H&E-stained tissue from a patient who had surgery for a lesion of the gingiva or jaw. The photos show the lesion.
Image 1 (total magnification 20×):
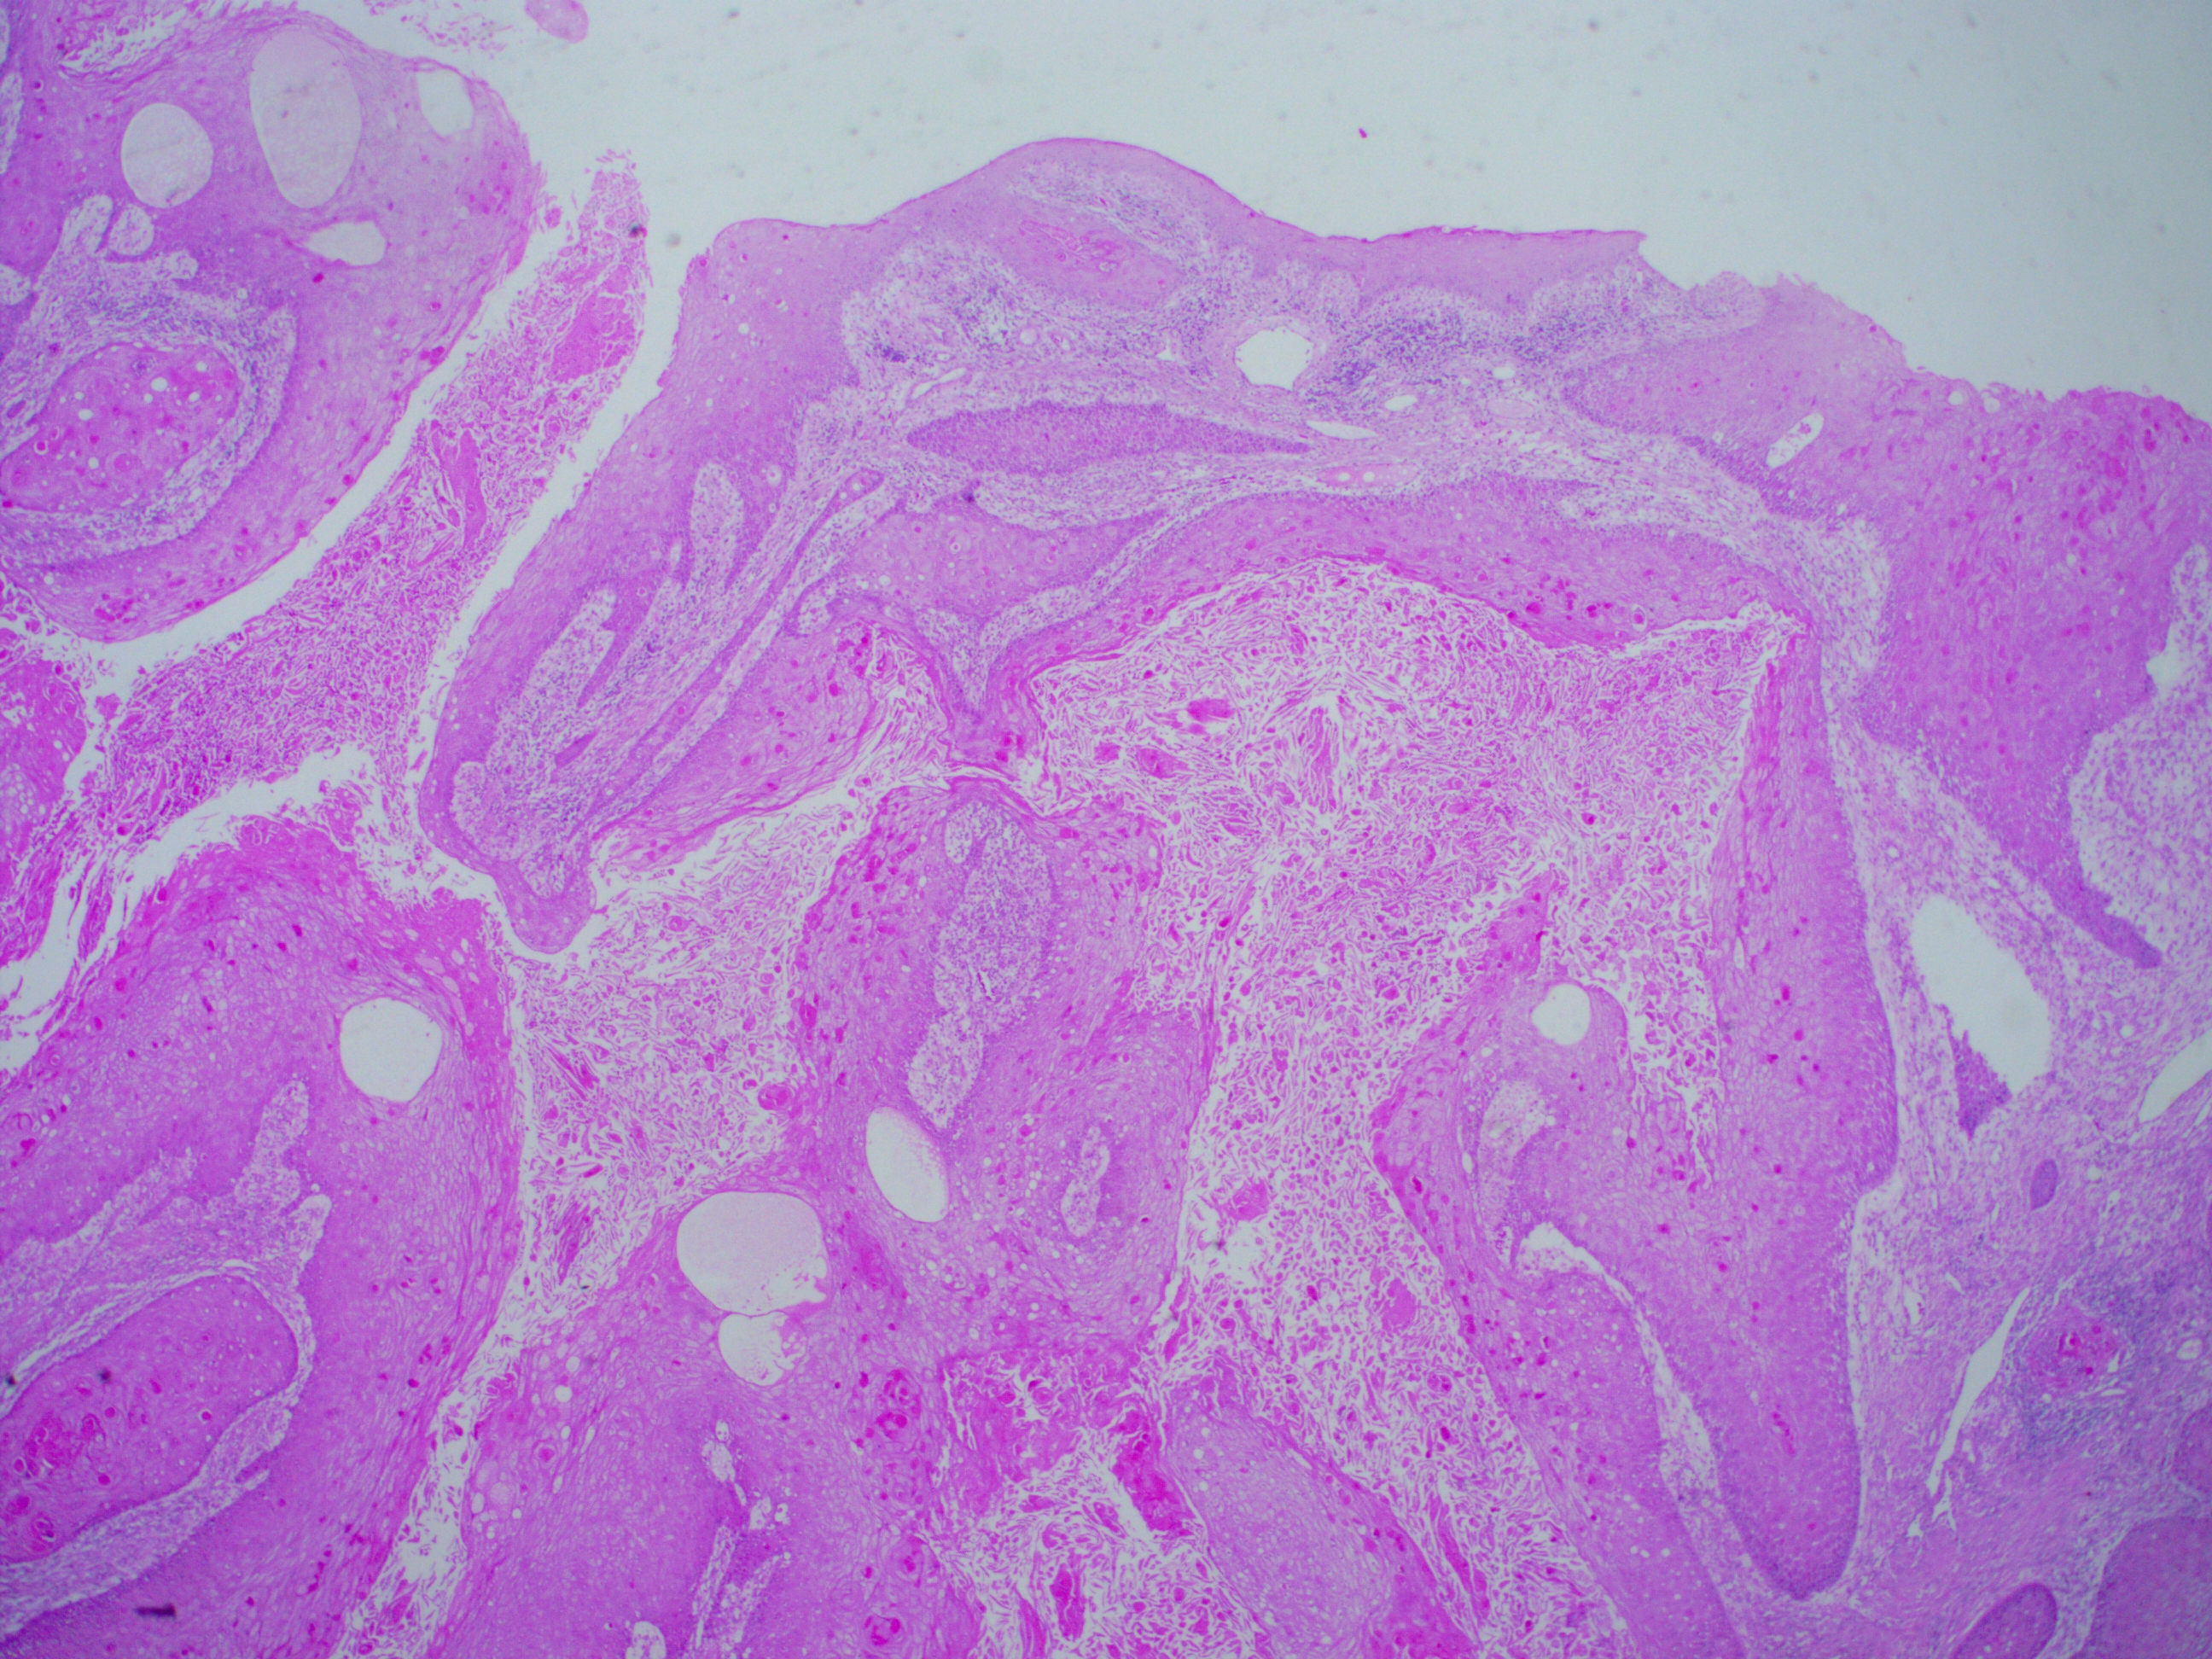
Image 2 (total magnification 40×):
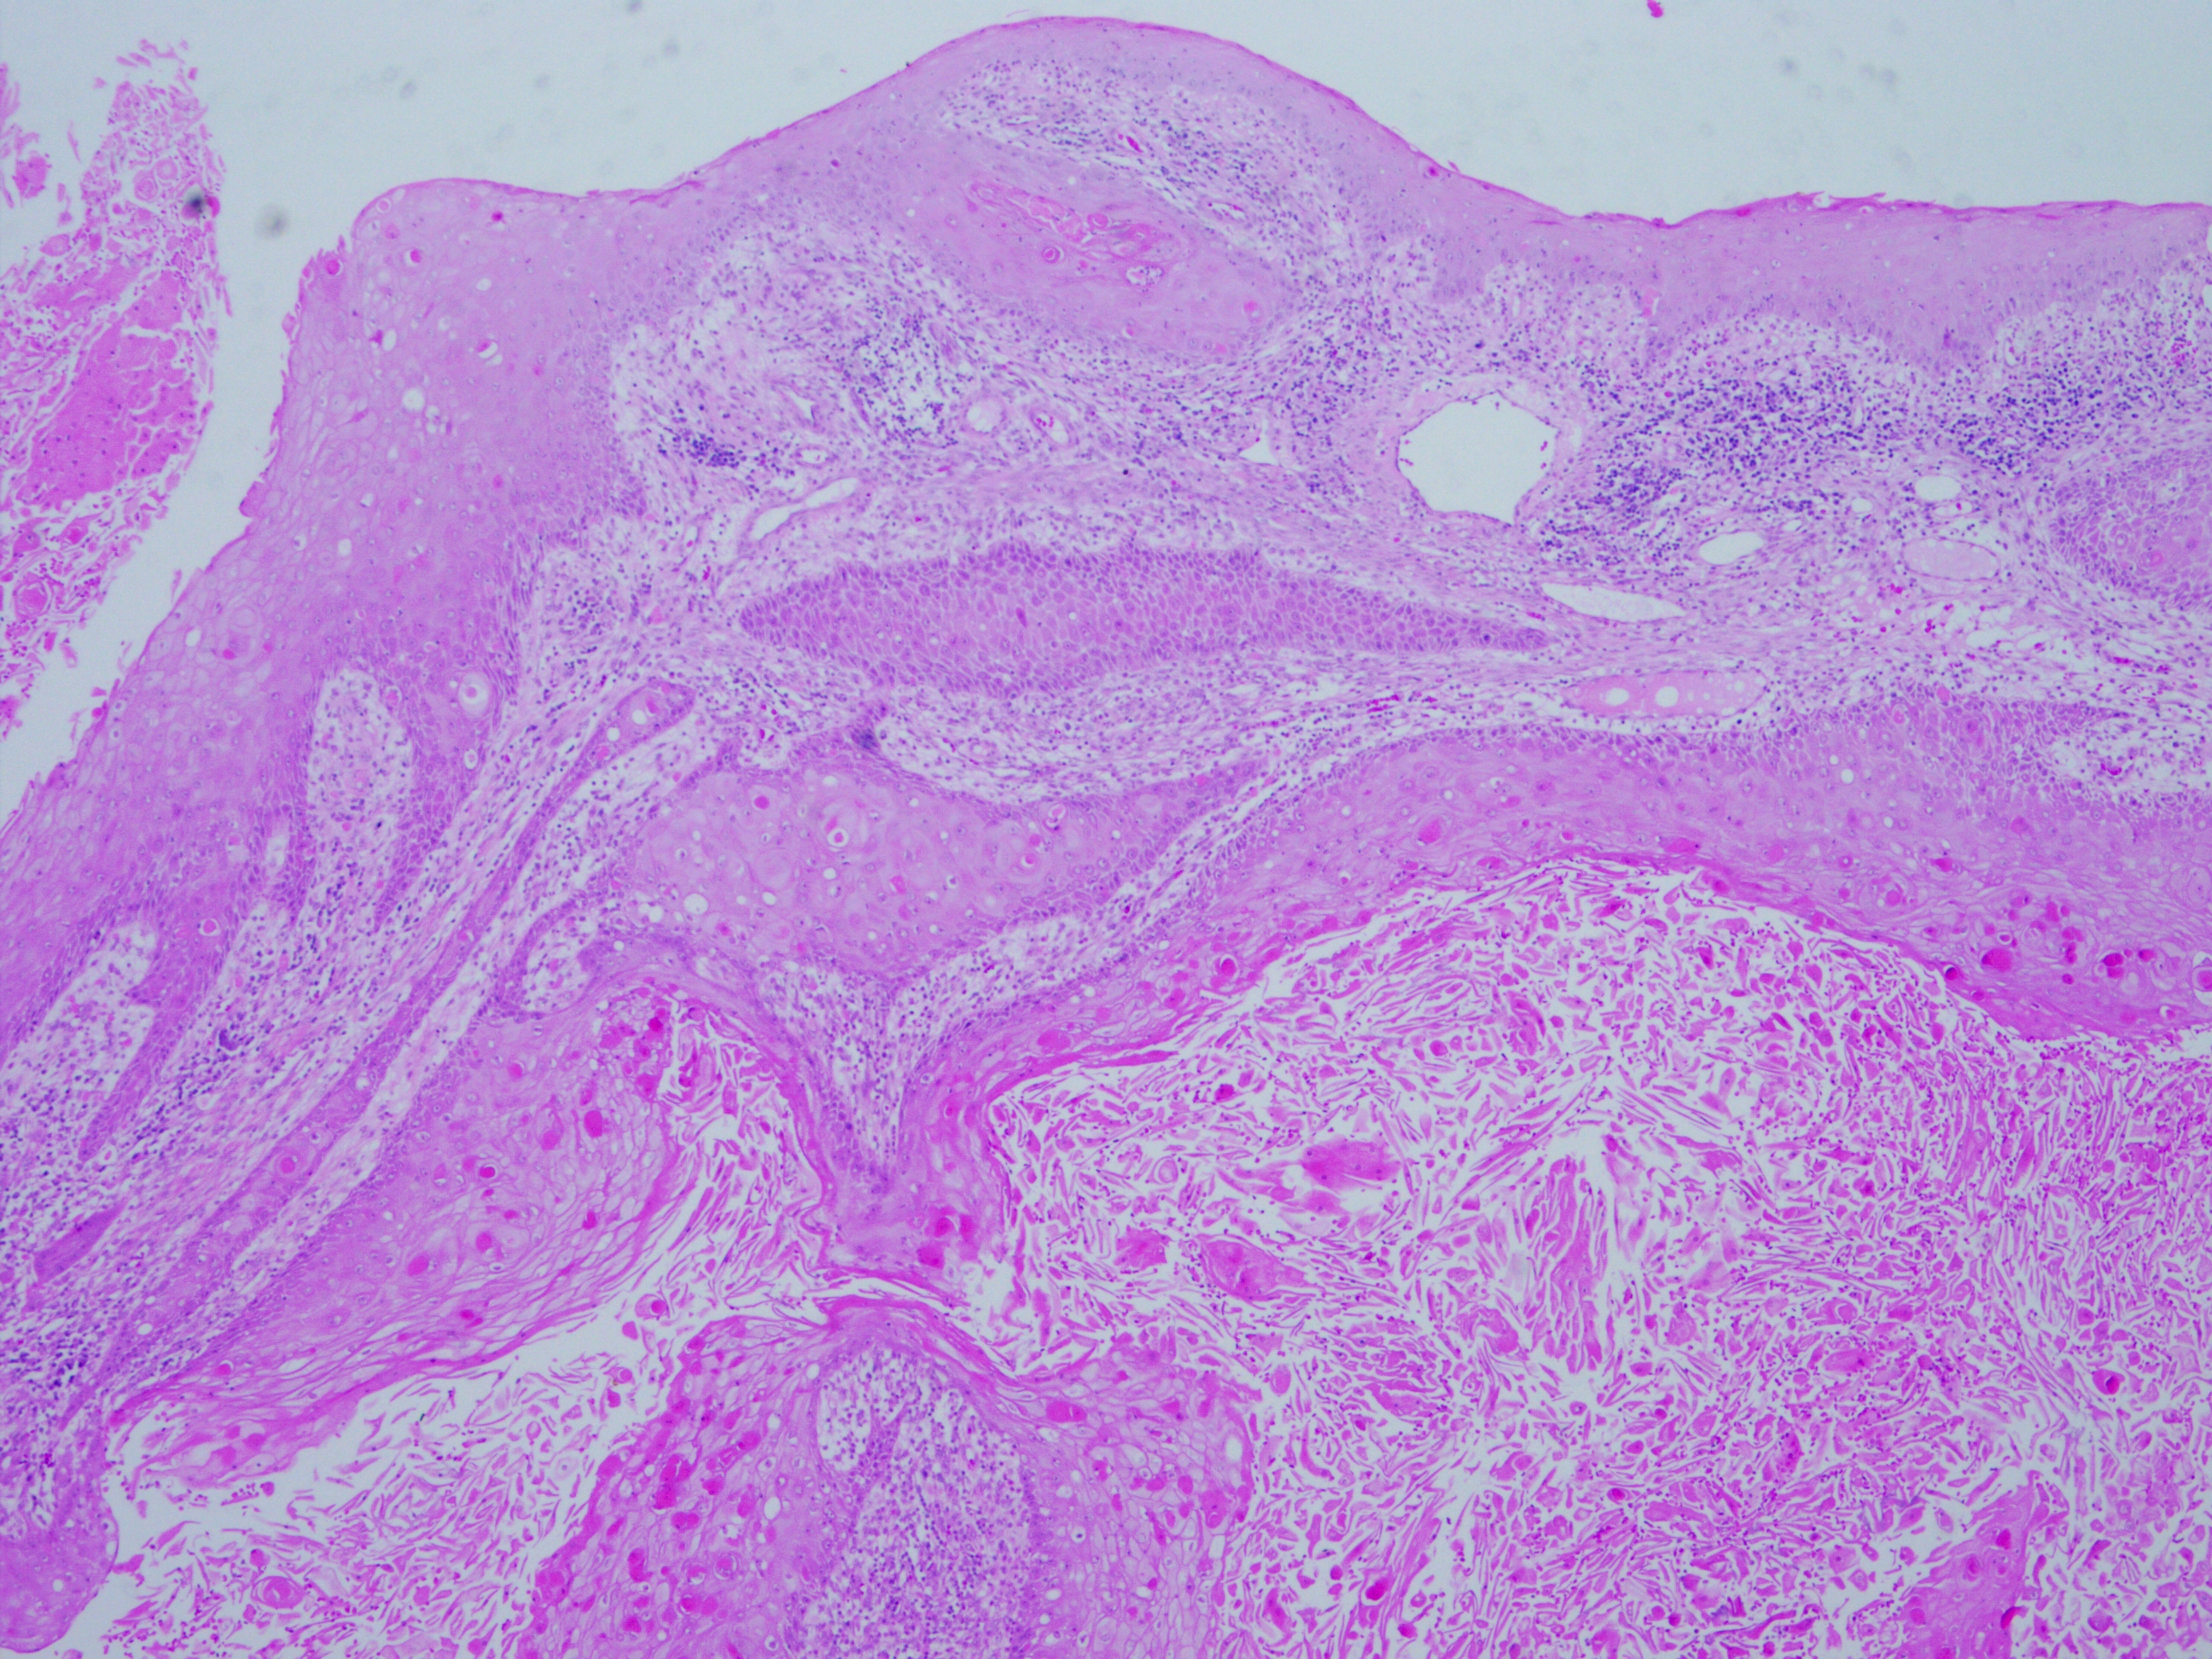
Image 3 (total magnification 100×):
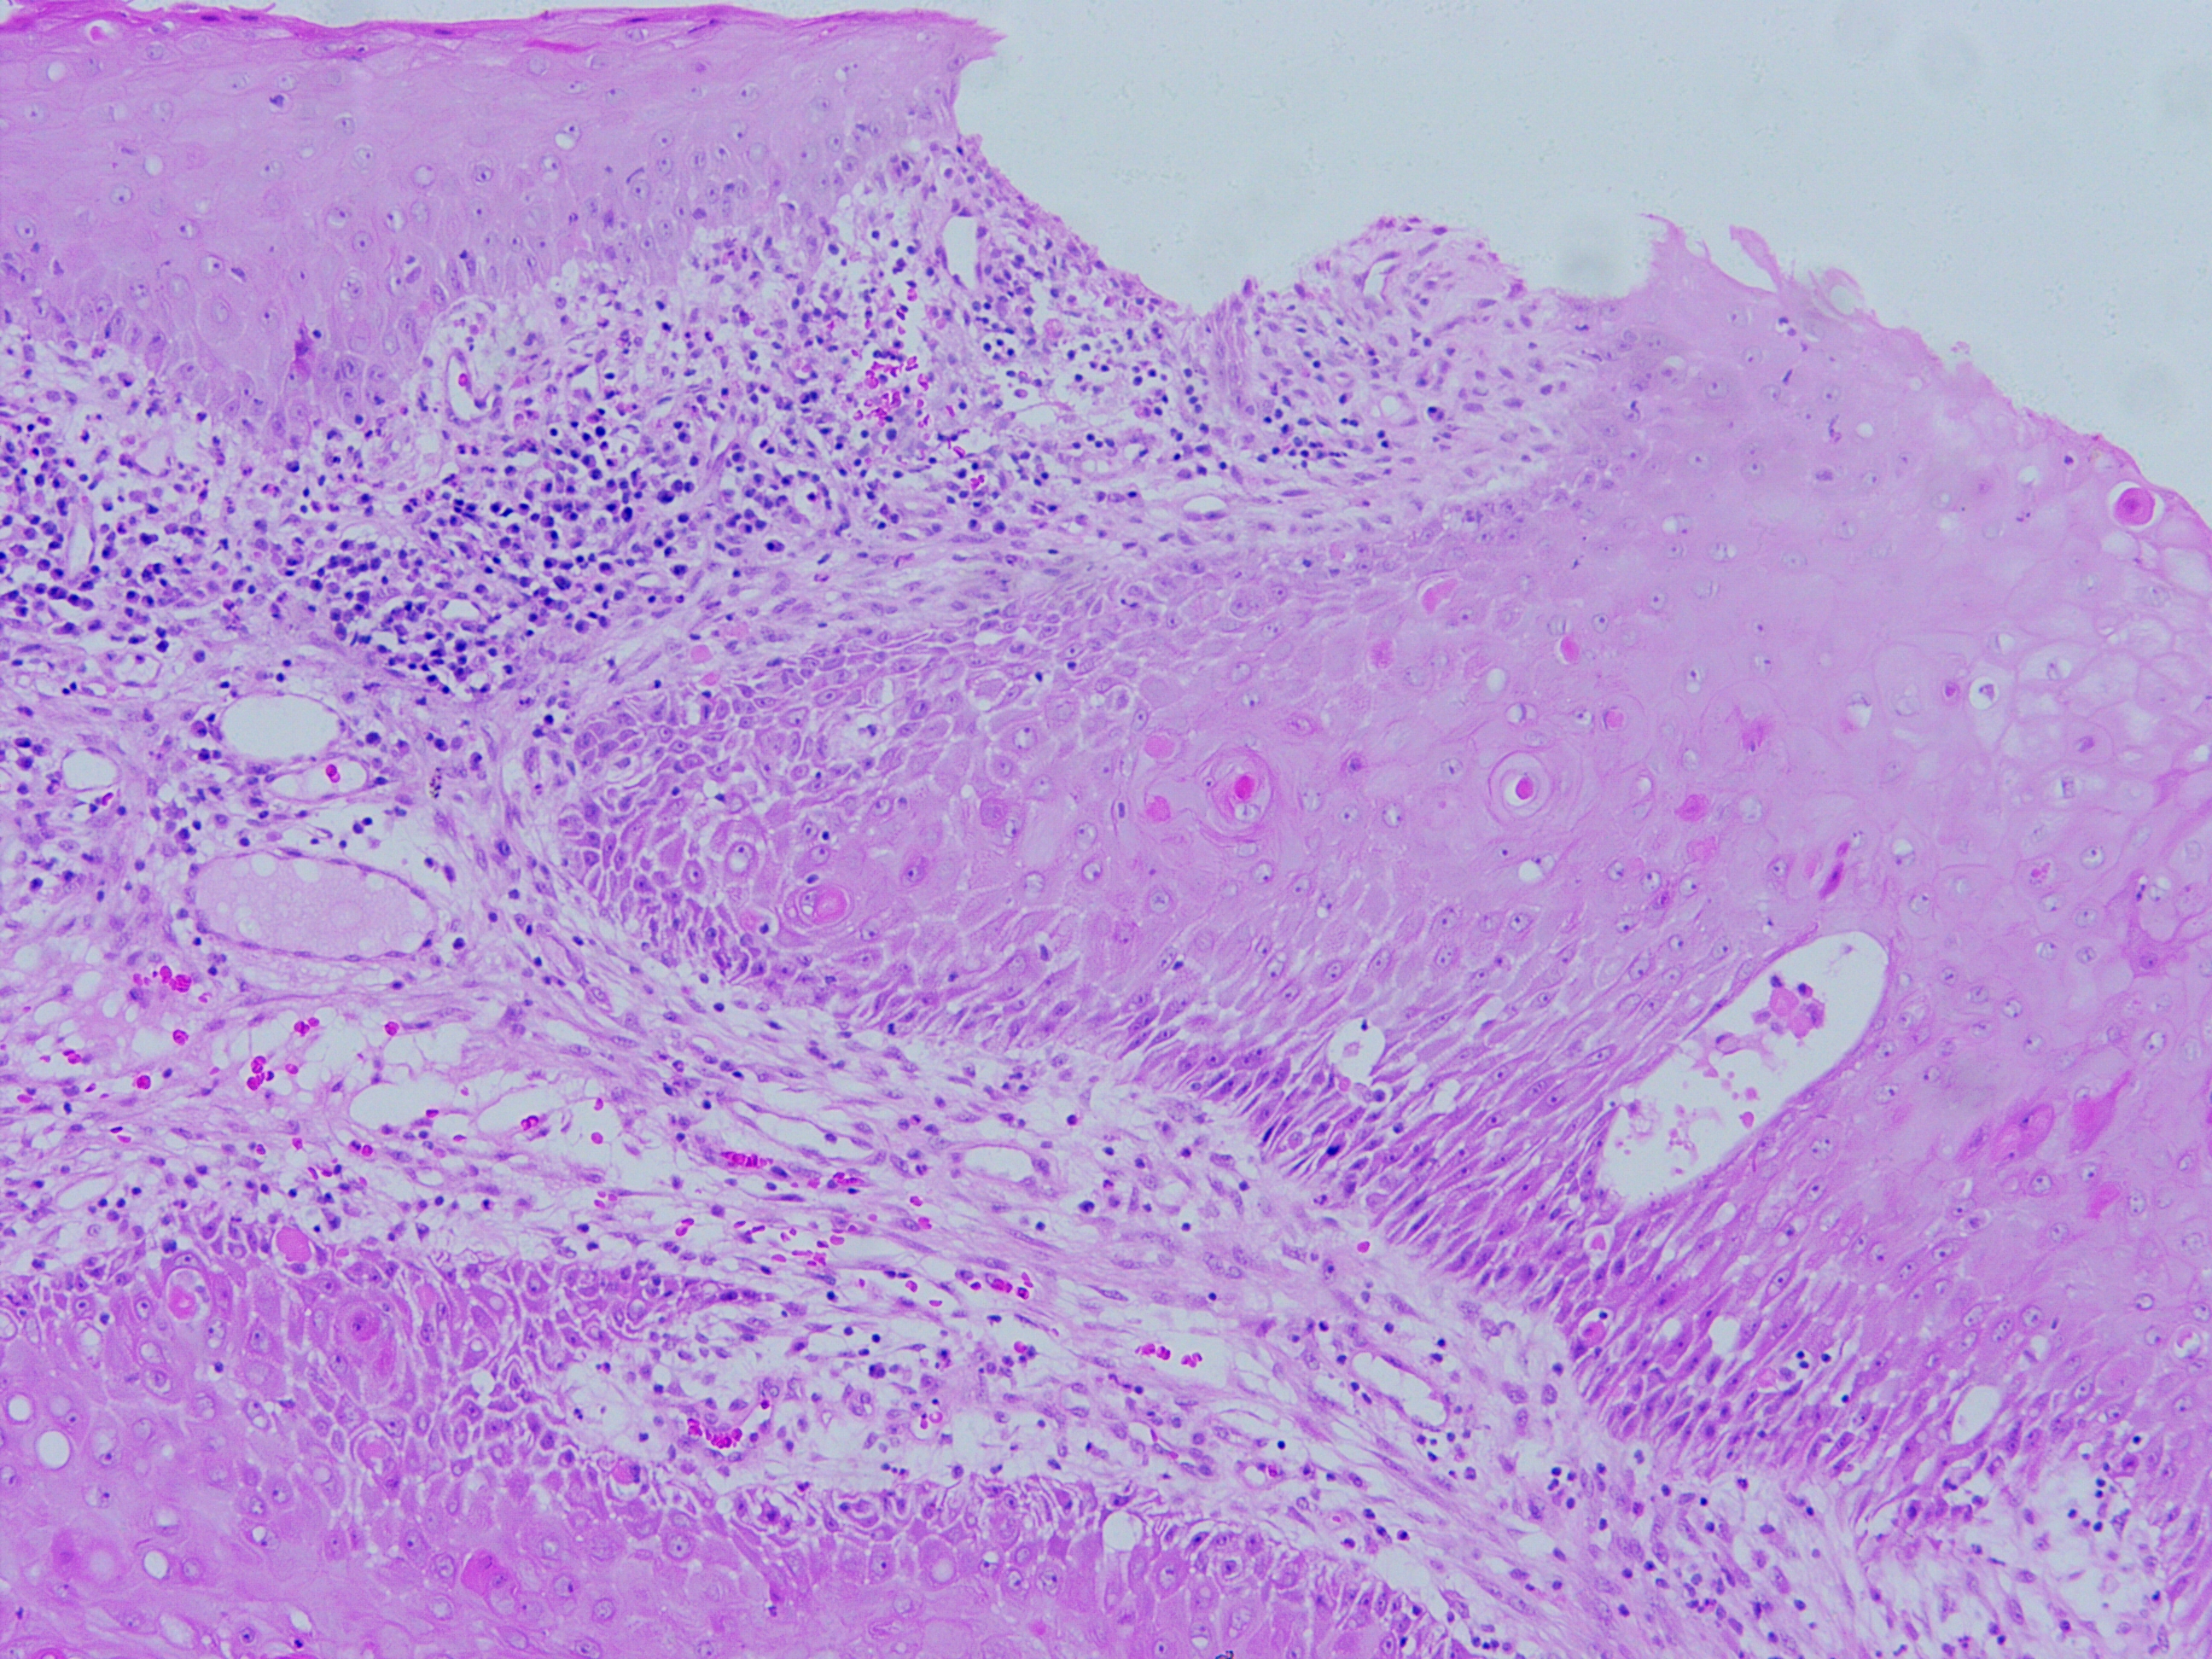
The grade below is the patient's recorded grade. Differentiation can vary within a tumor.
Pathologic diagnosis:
Well differentiated oral squamous cell carcinoma.